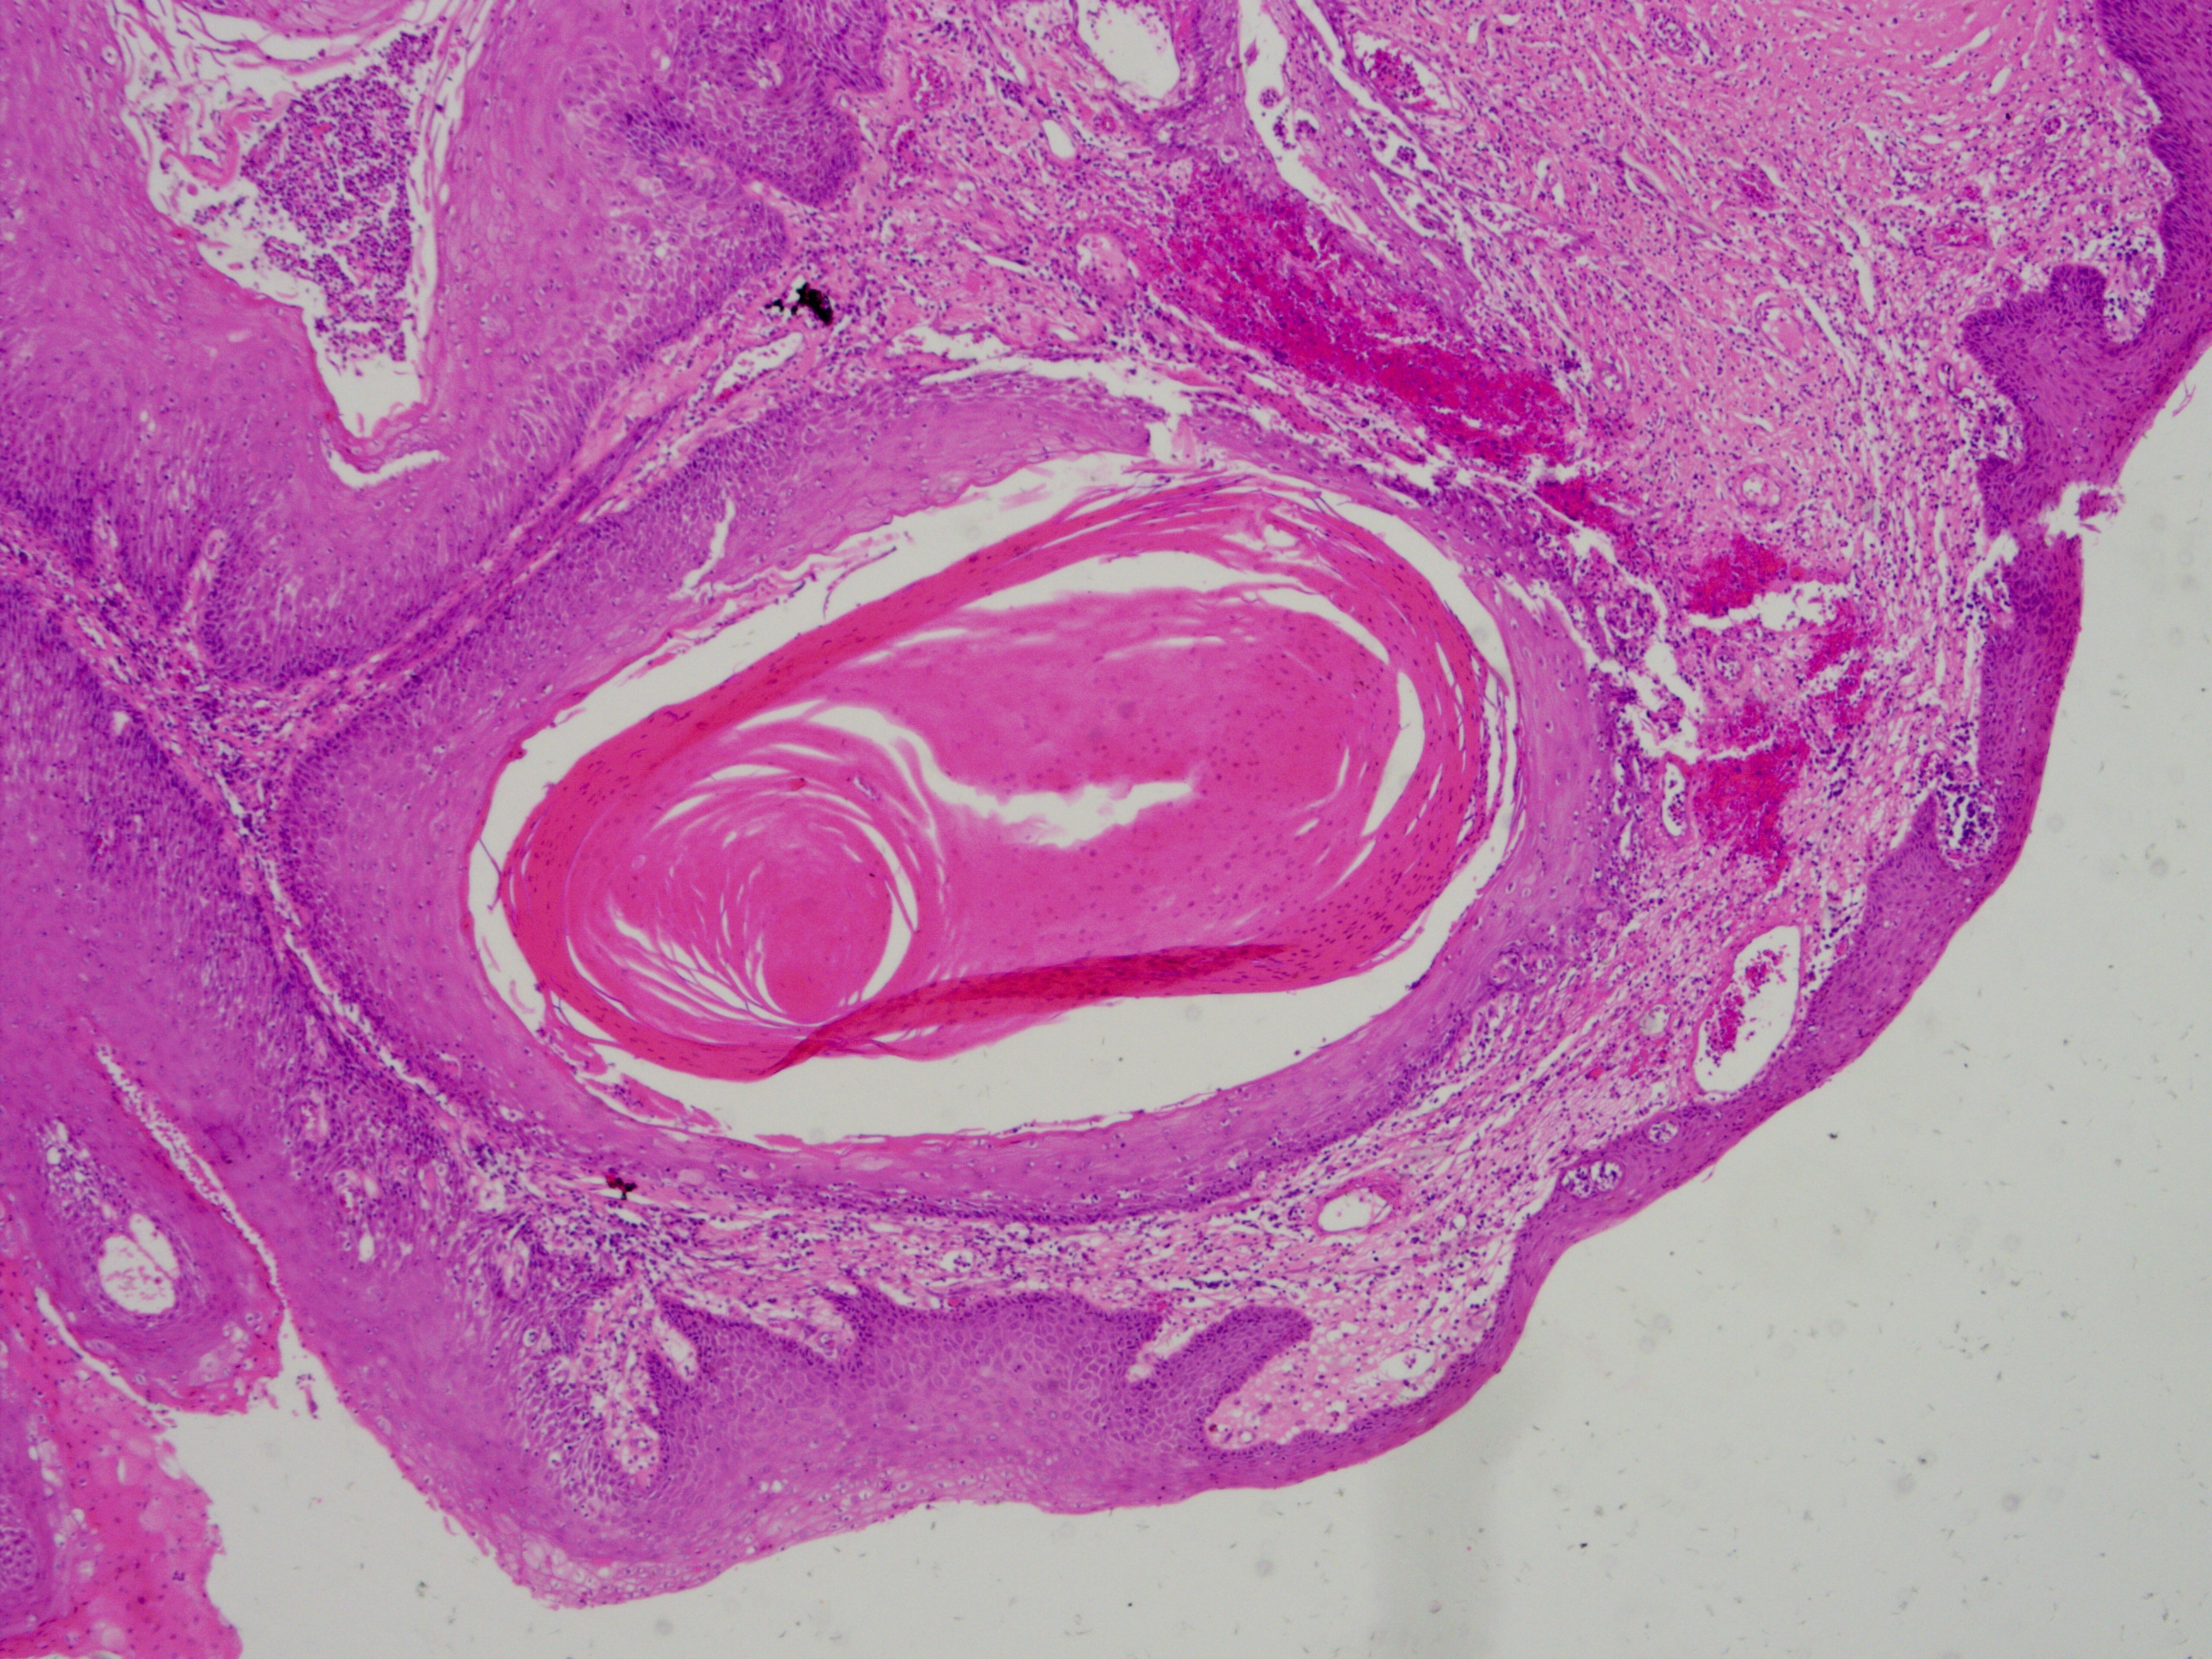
Above: total magnification 40×.
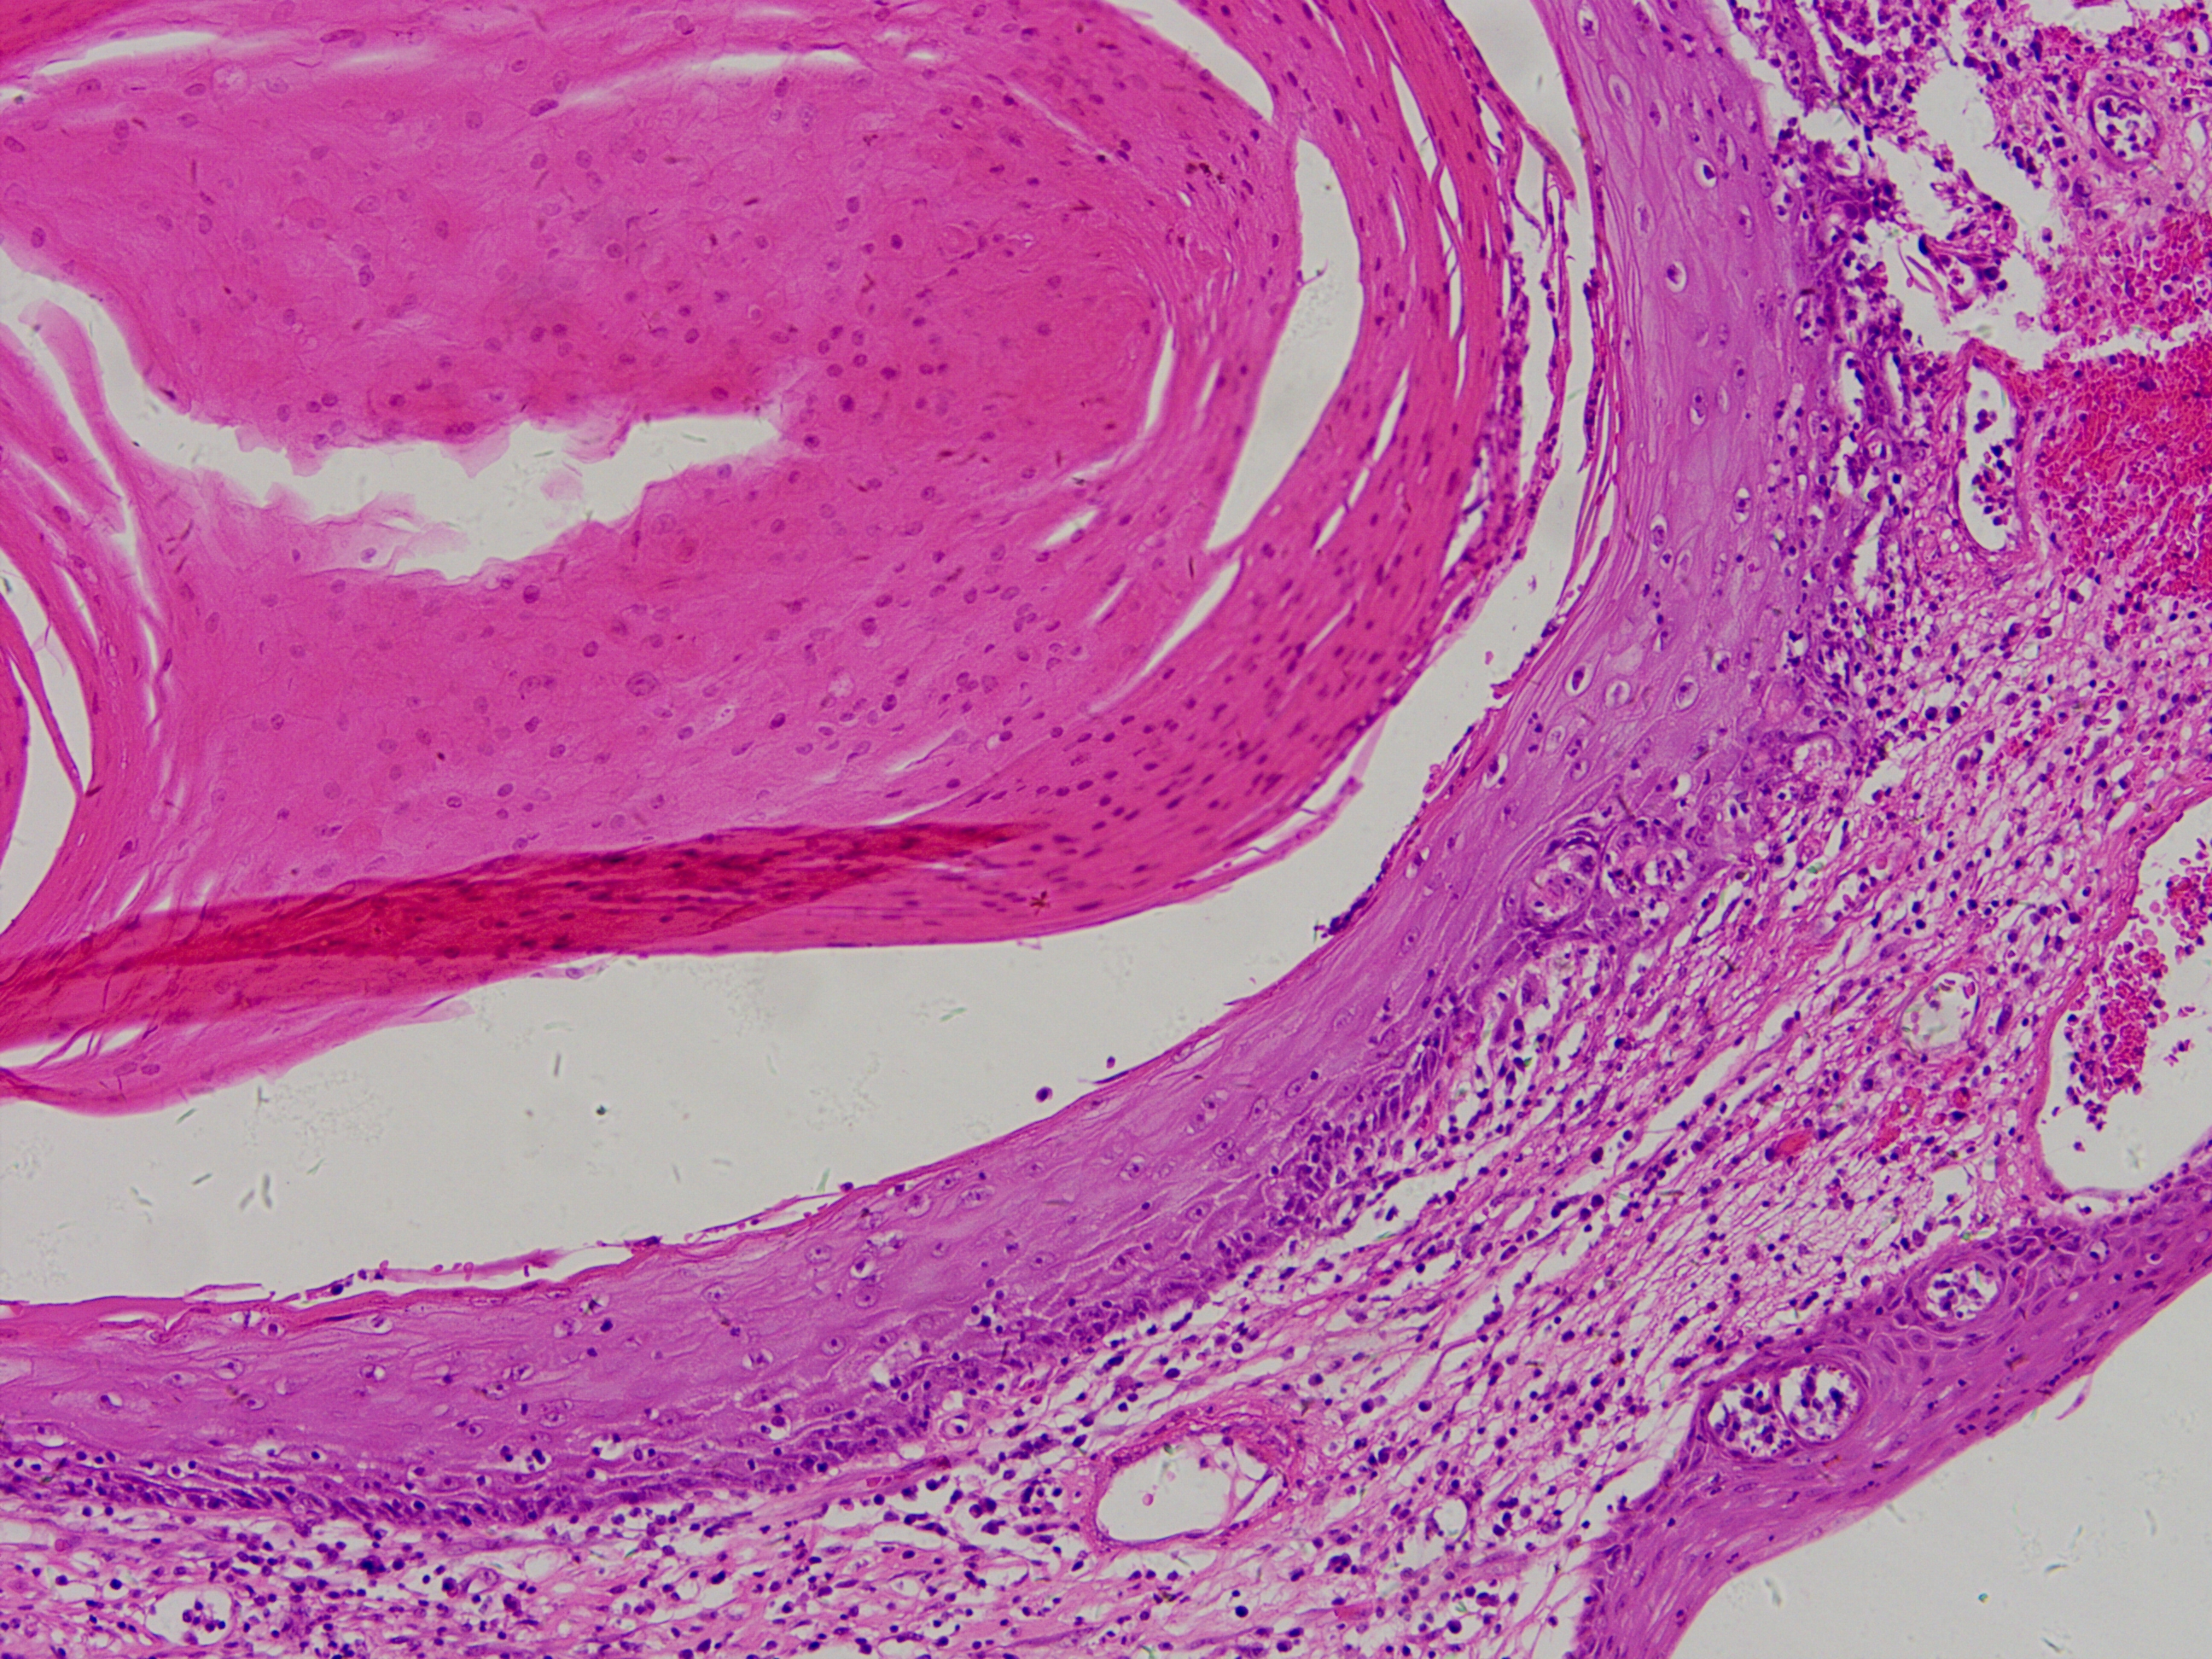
Above: total magnification 100×.
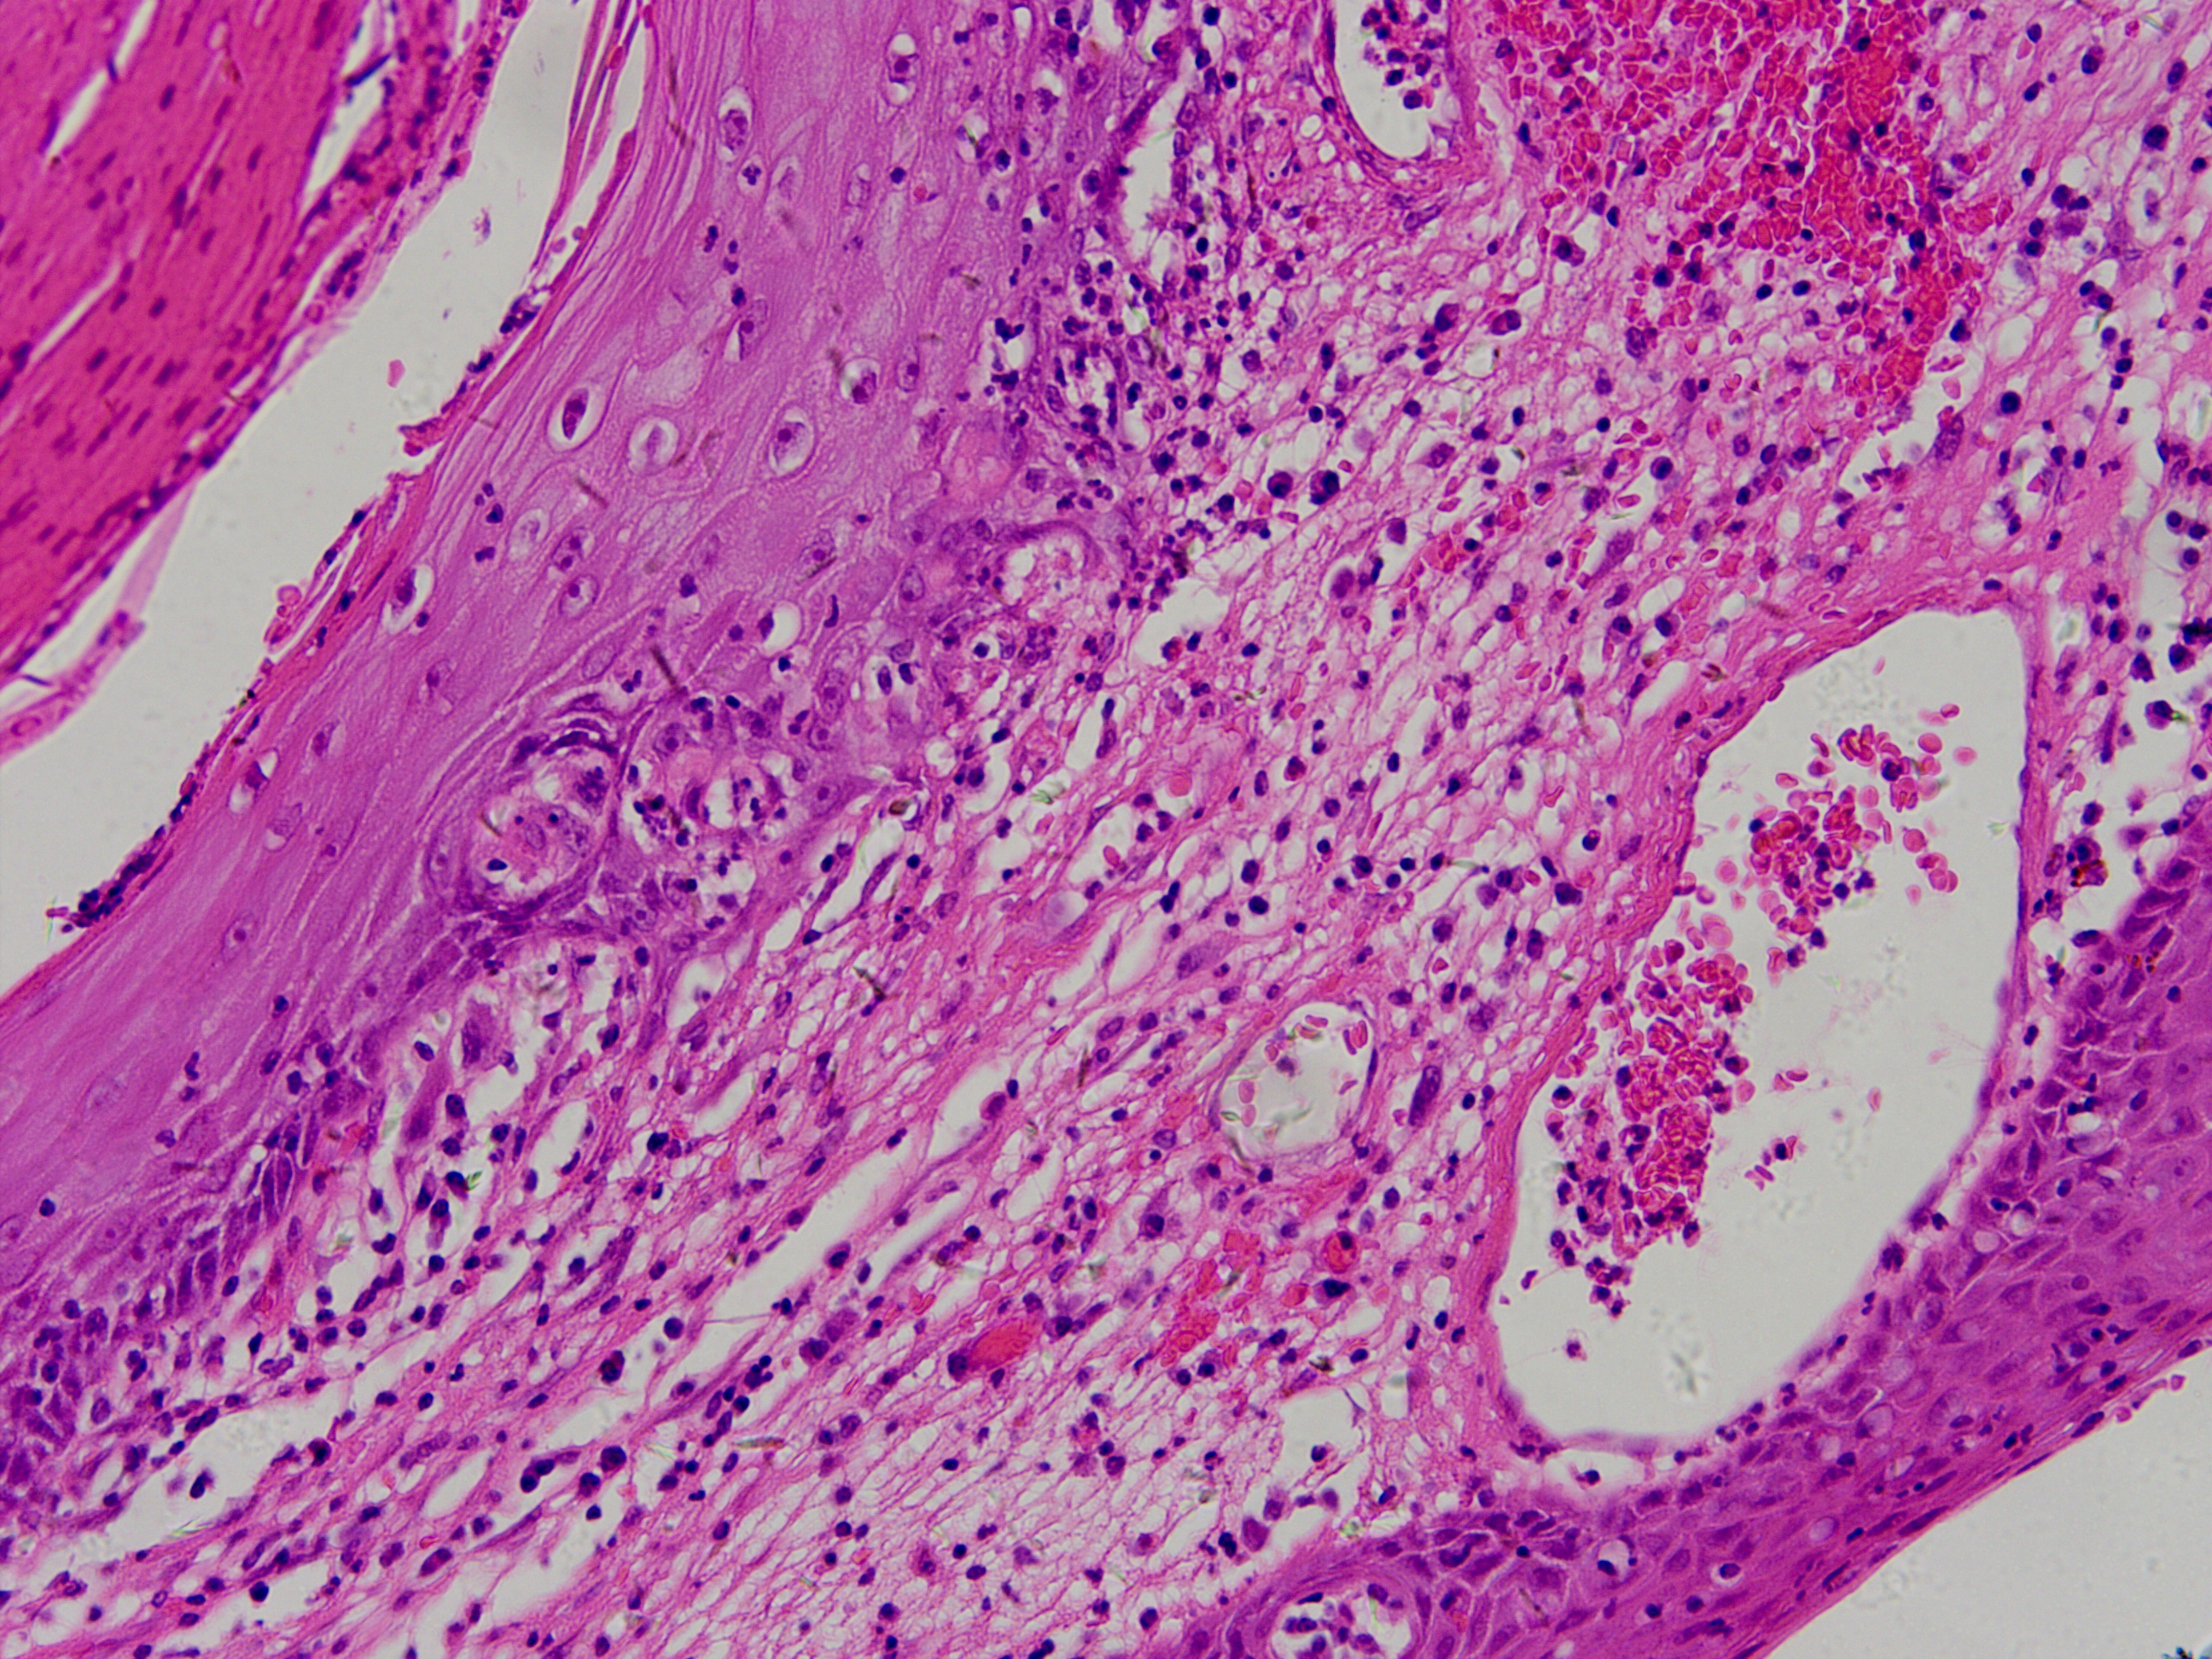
Above: total magnification 200×.
Paraffin section from the inner cheek, H&E: three views of one area from the tumor.
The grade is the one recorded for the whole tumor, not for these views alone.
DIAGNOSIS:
Well differentiated squamous cell carcinoma (G1).